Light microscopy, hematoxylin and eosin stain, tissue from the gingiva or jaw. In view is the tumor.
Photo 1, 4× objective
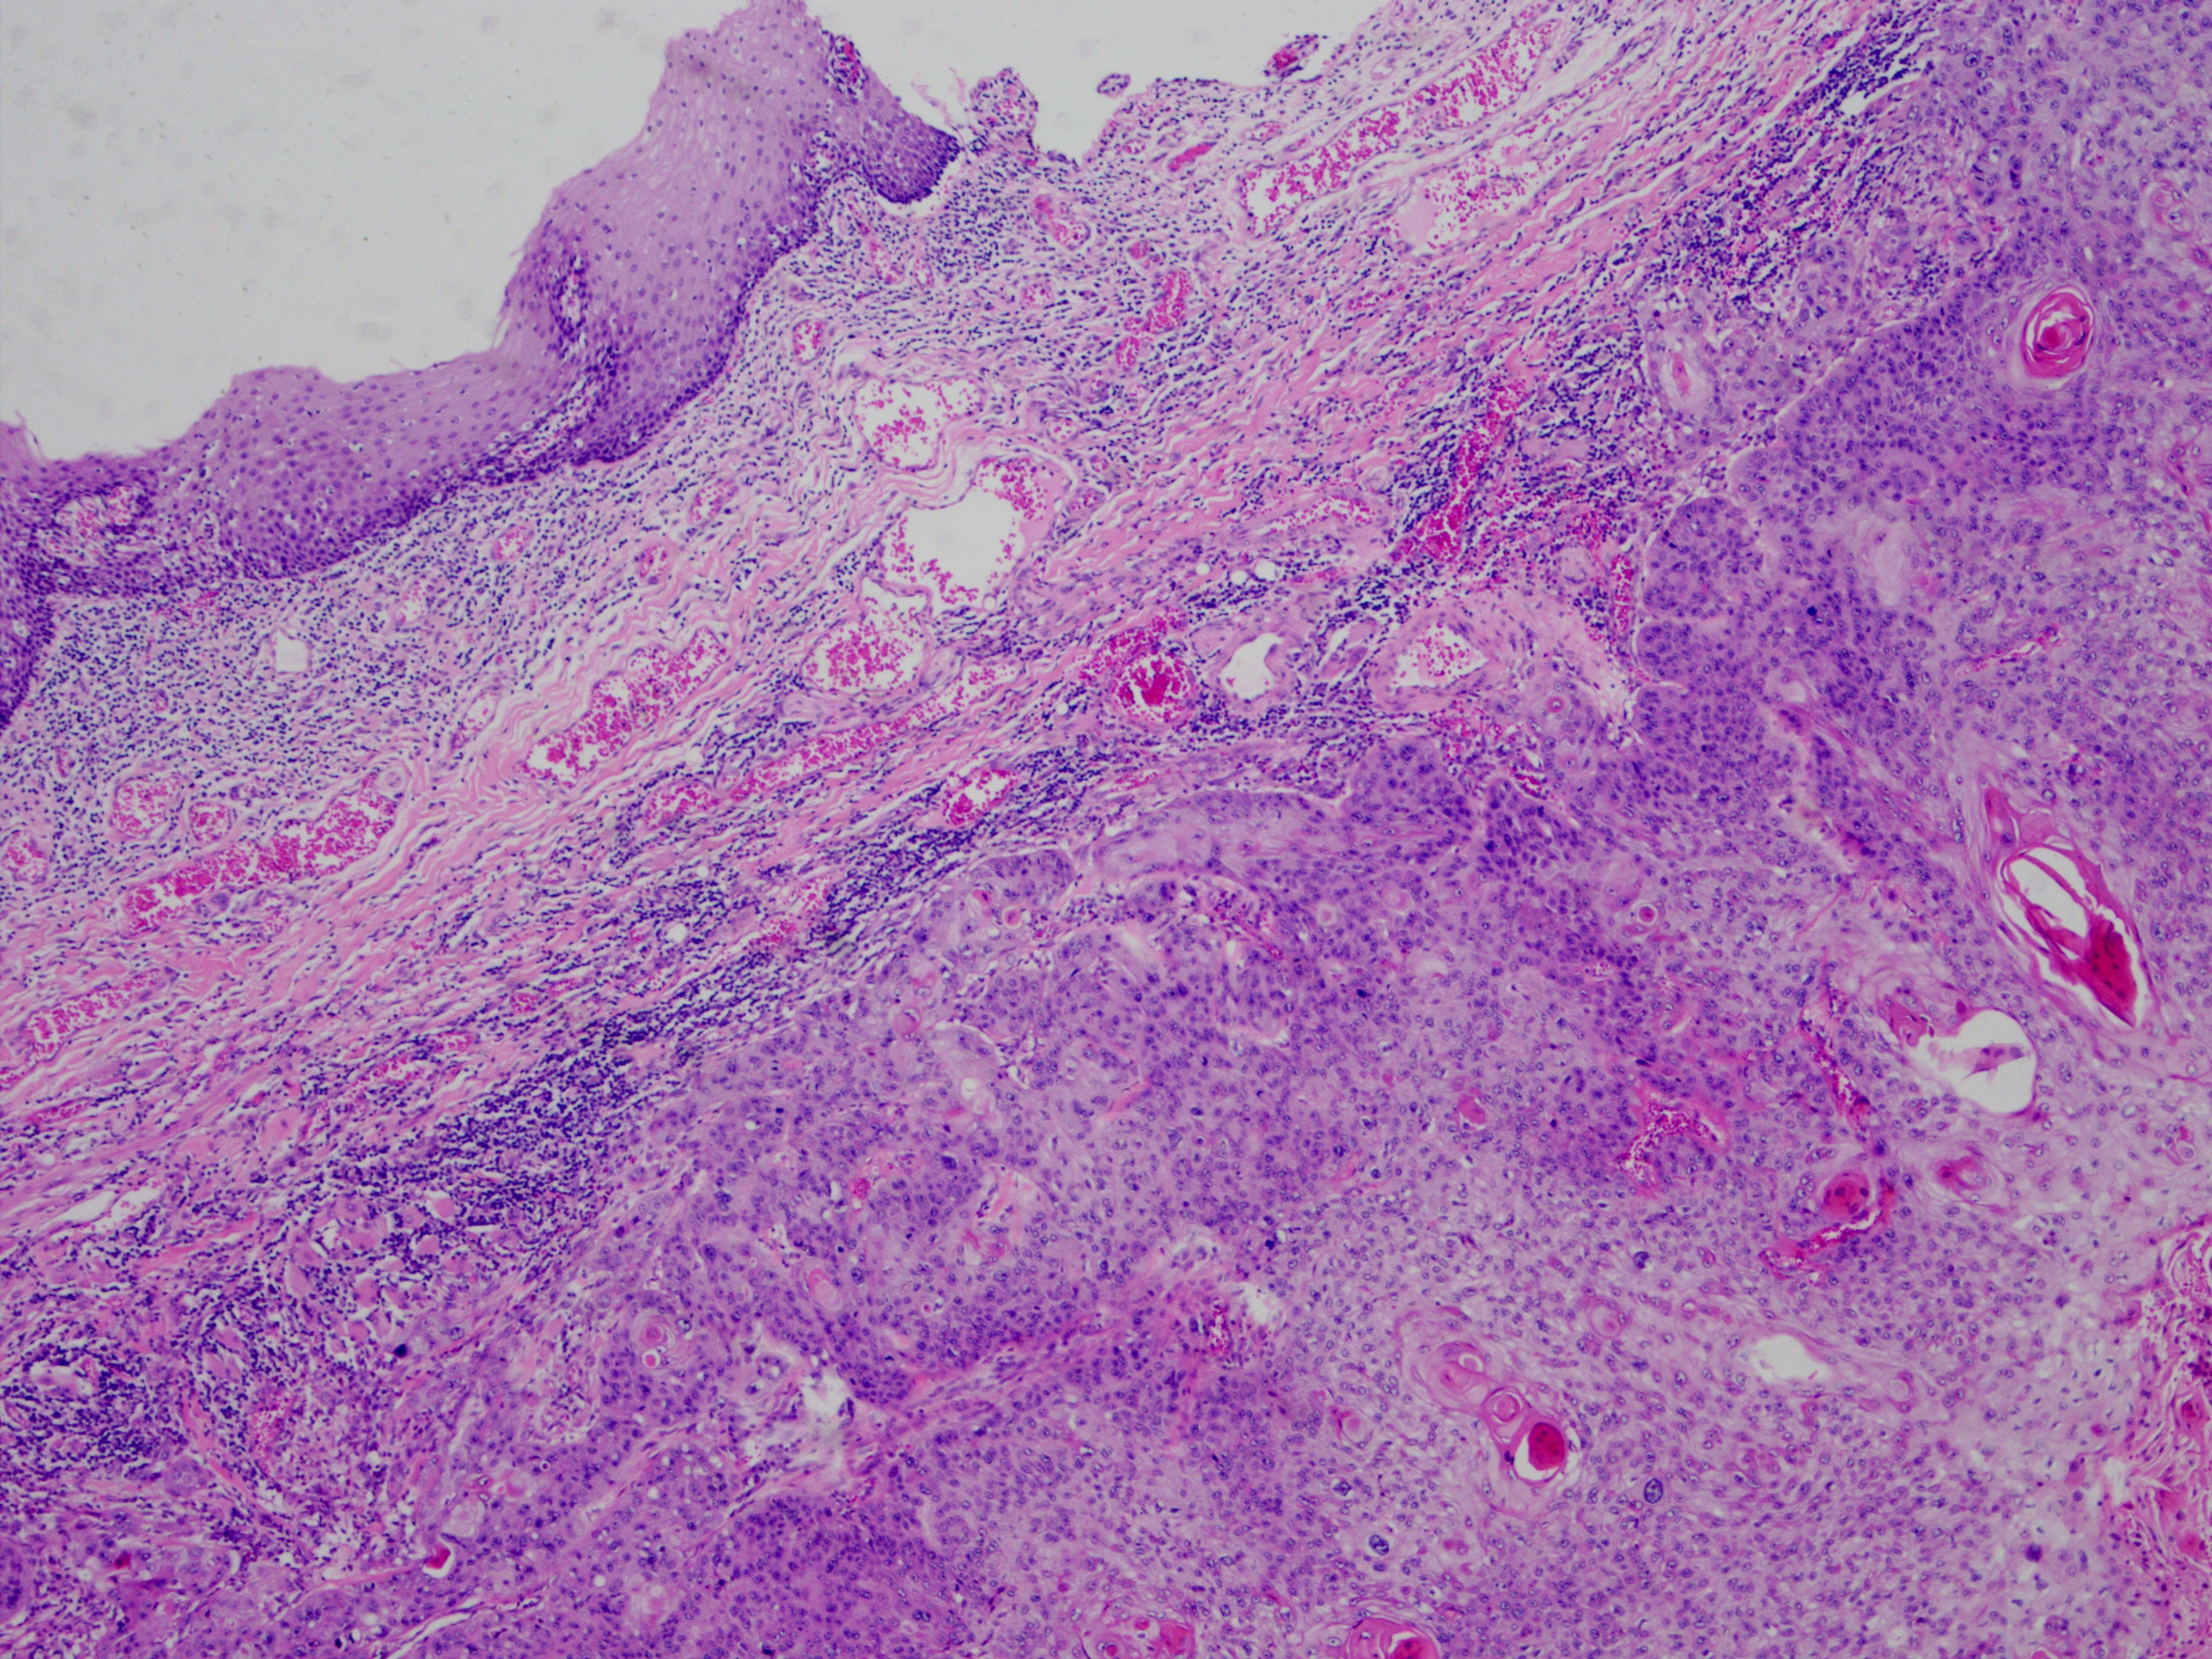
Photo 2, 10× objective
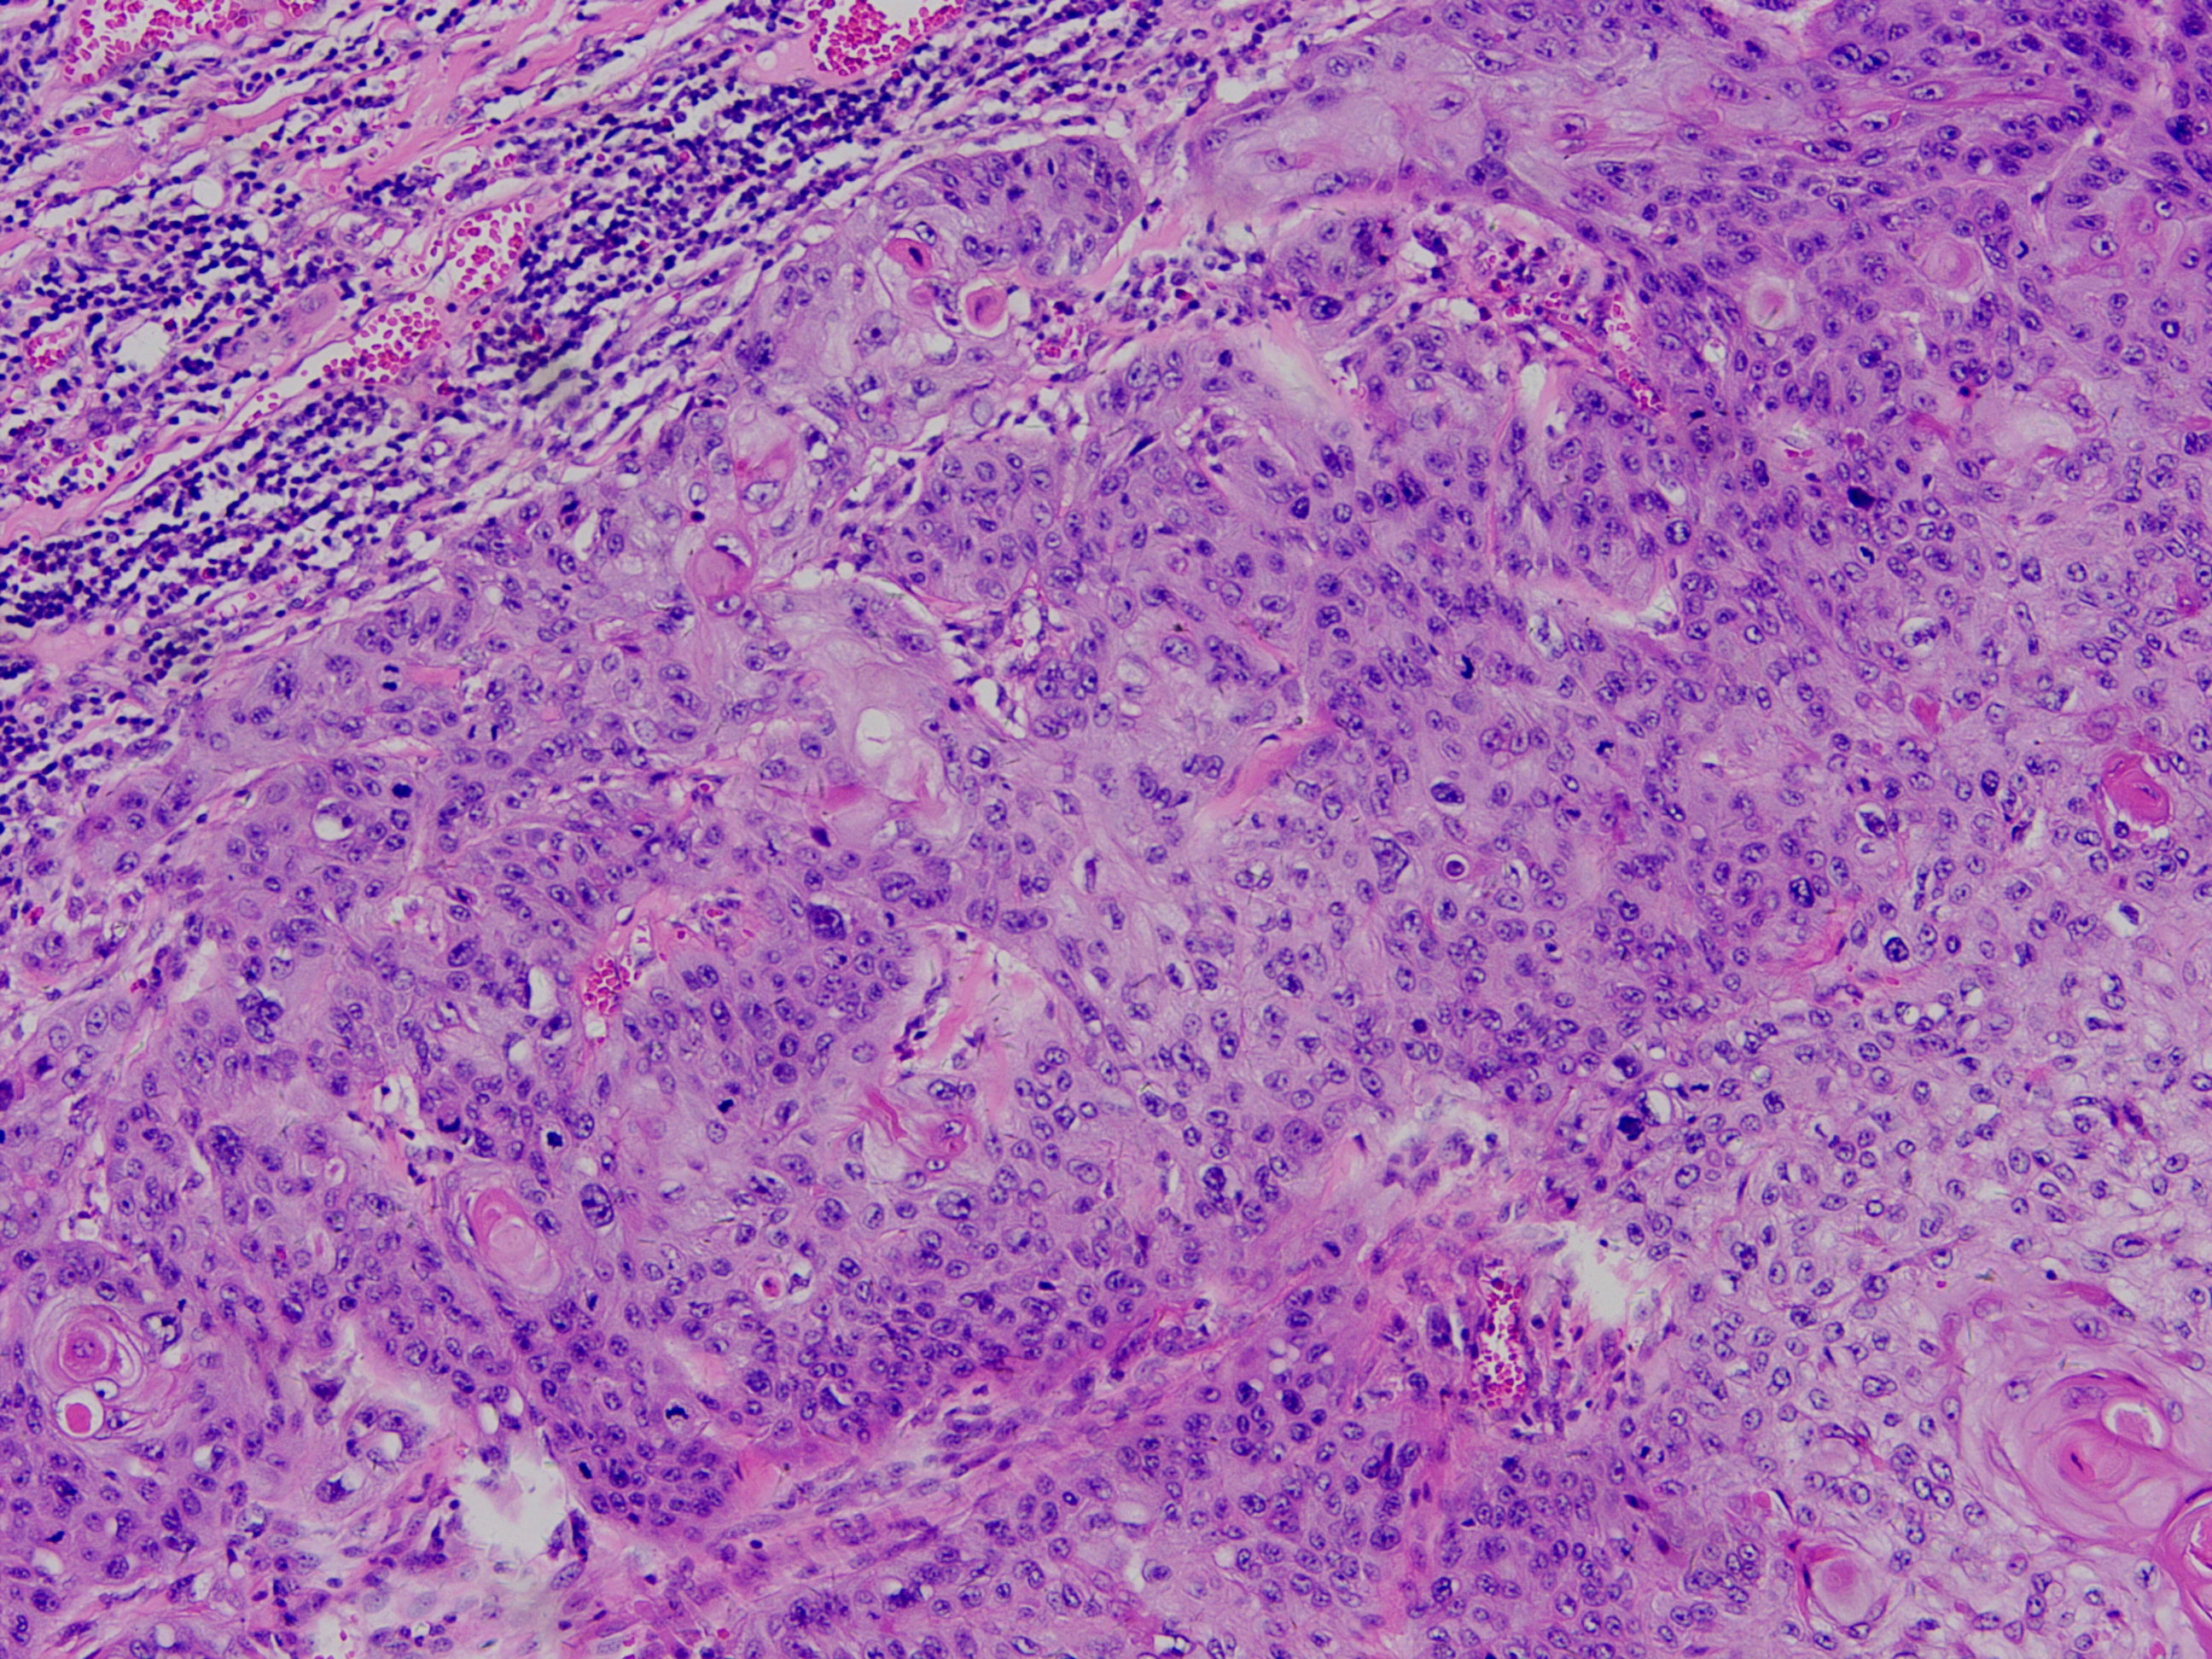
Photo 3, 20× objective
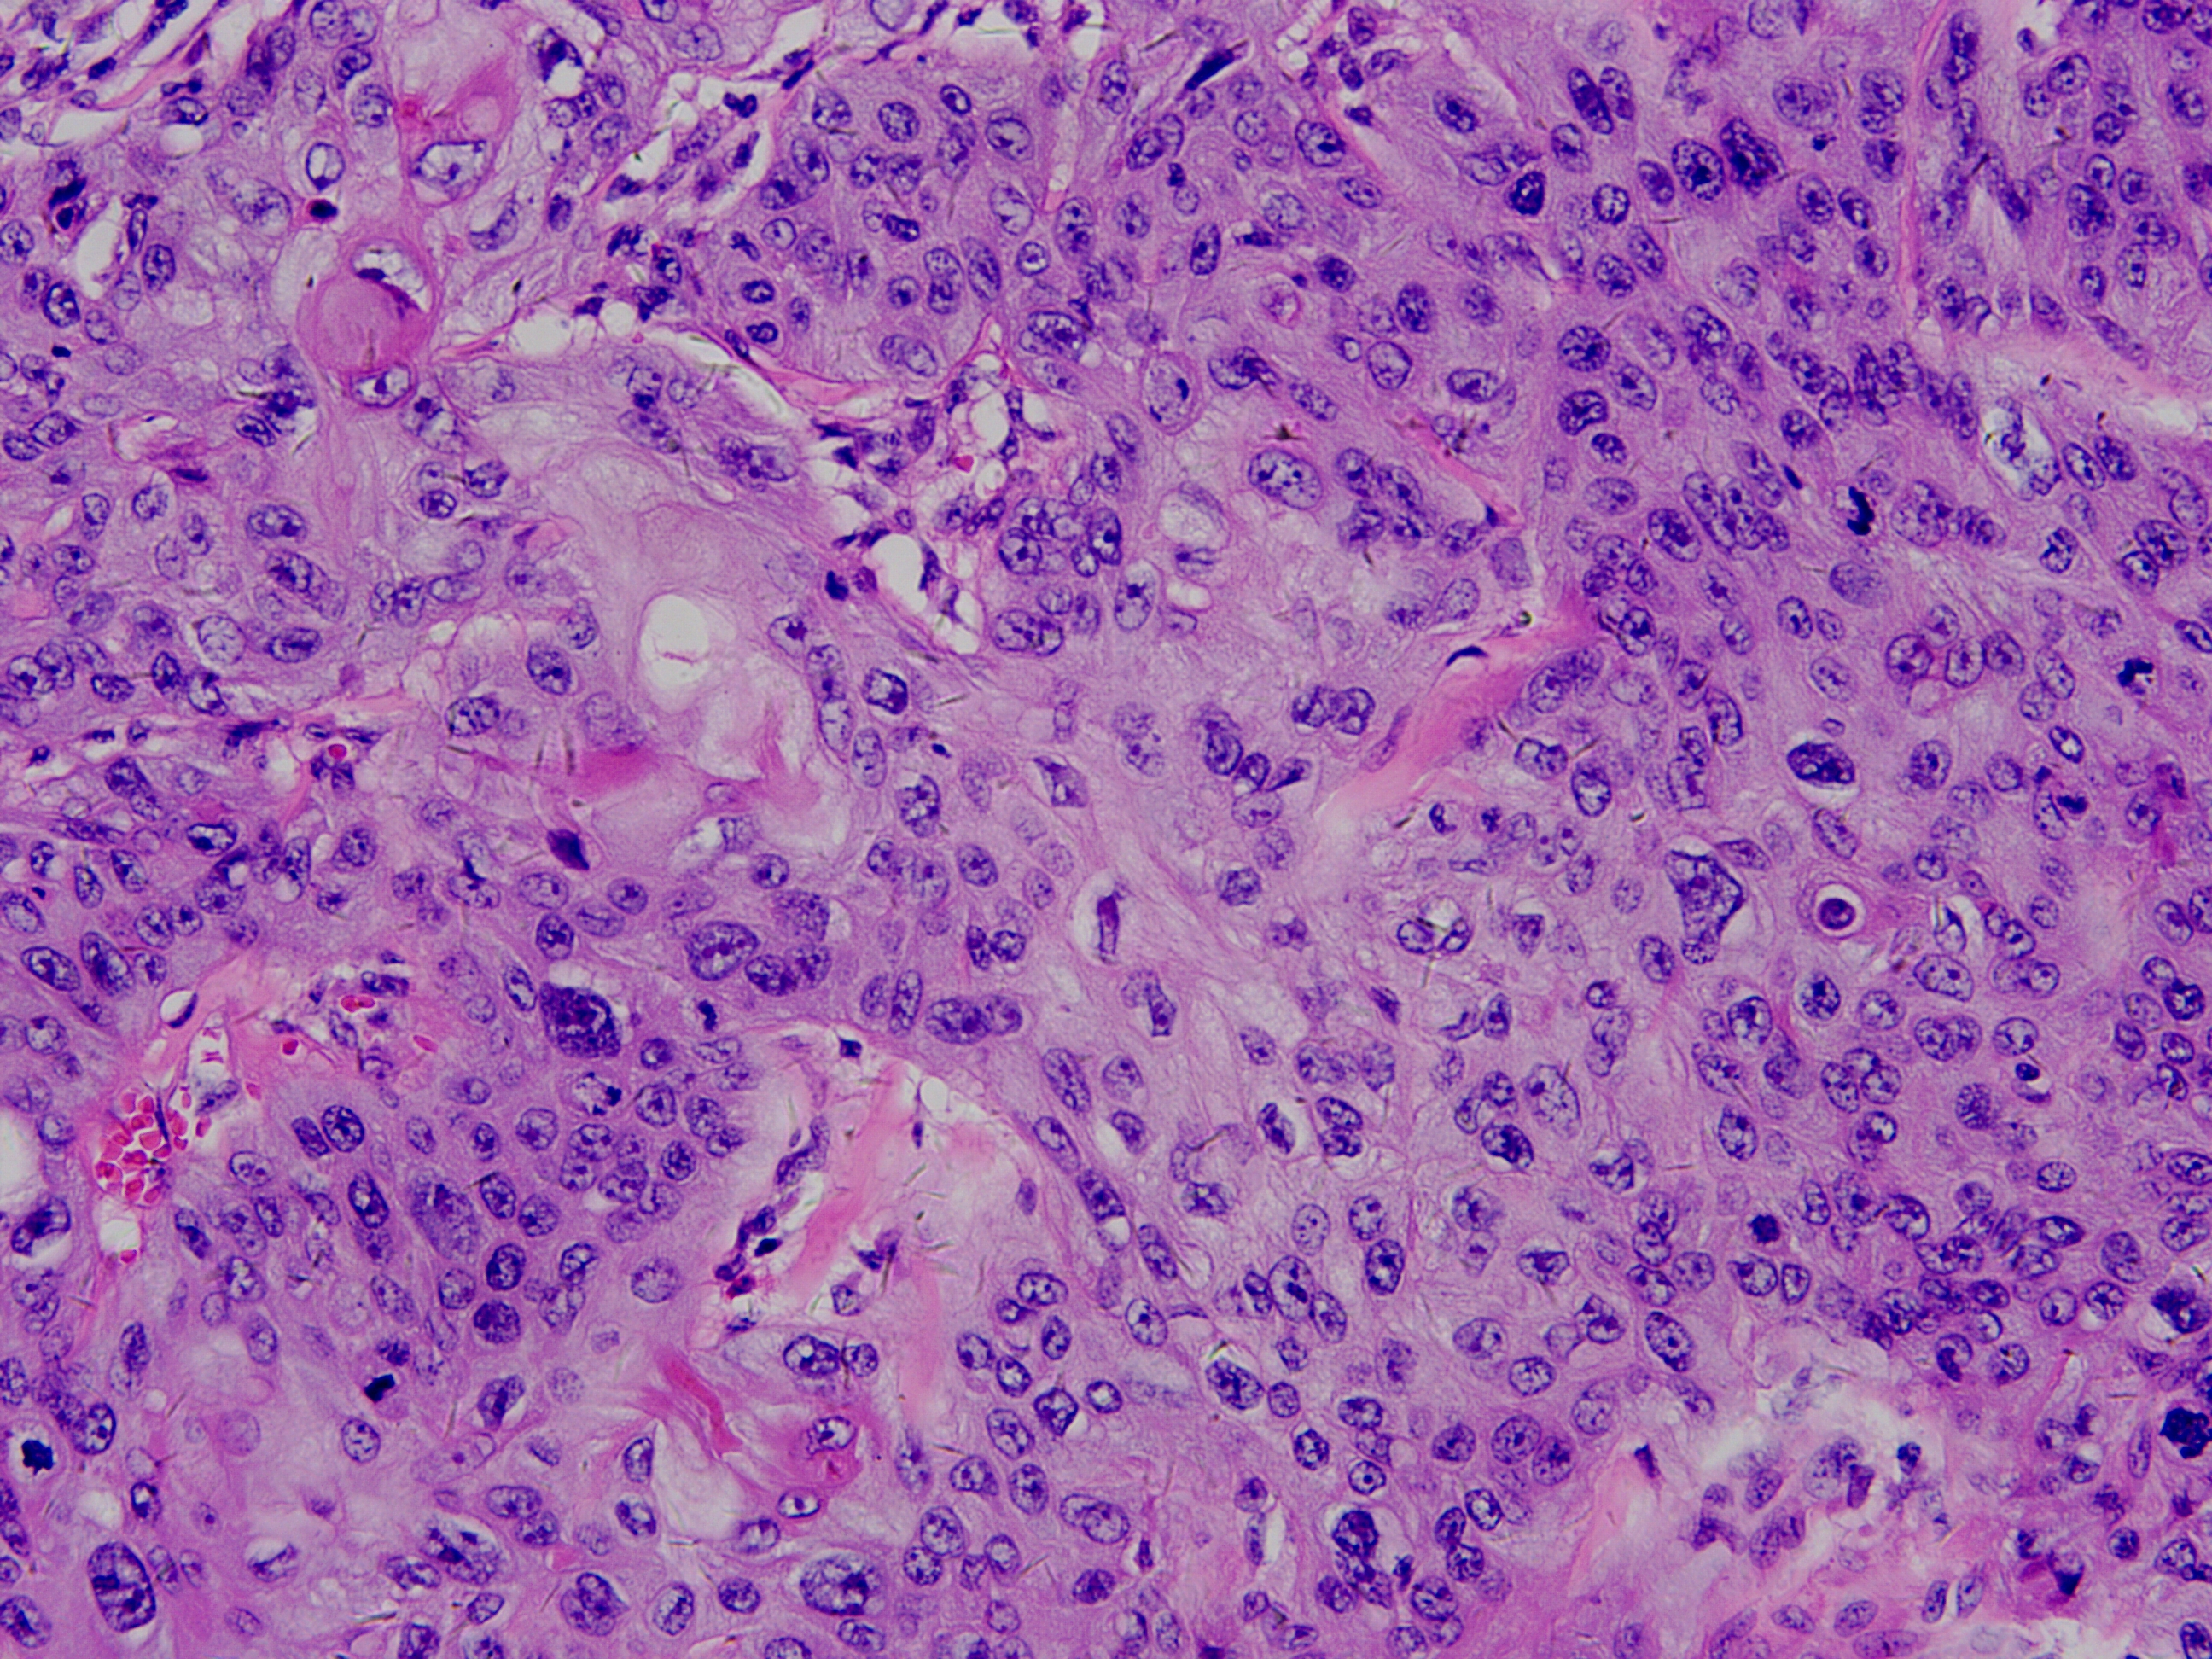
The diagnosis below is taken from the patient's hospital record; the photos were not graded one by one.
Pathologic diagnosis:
Oral squamous cell carcinoma, moderately differentiated.